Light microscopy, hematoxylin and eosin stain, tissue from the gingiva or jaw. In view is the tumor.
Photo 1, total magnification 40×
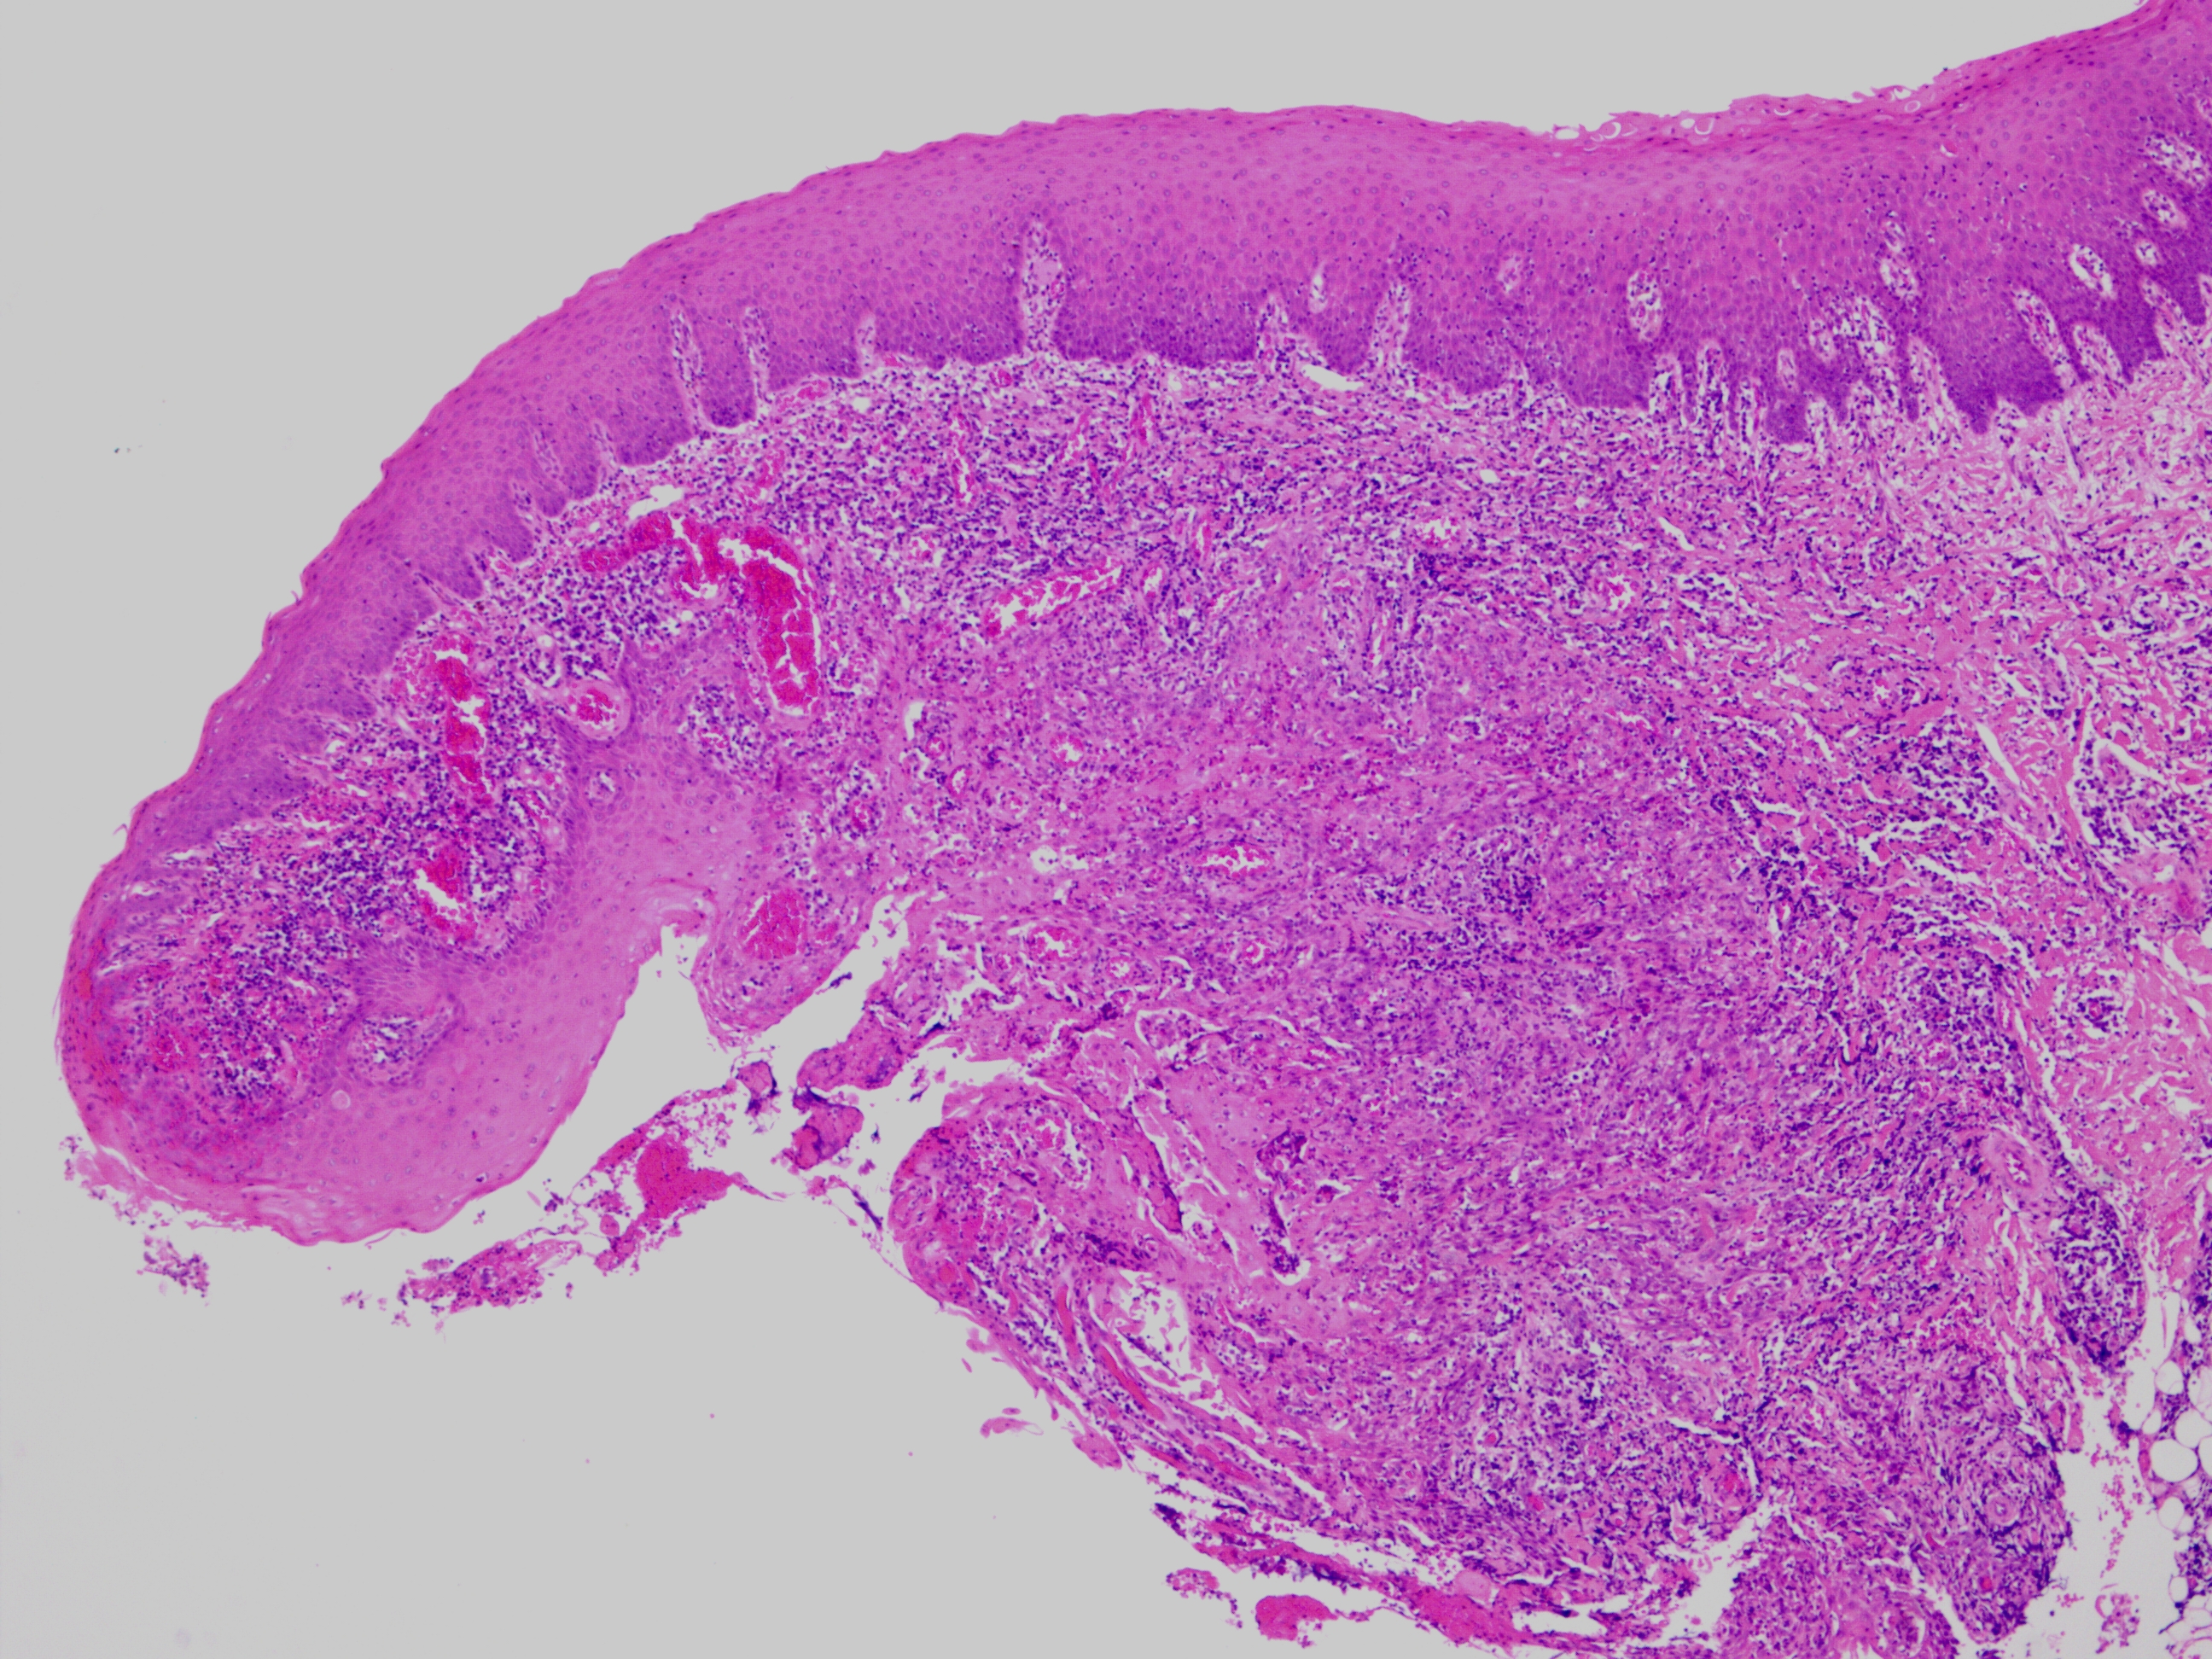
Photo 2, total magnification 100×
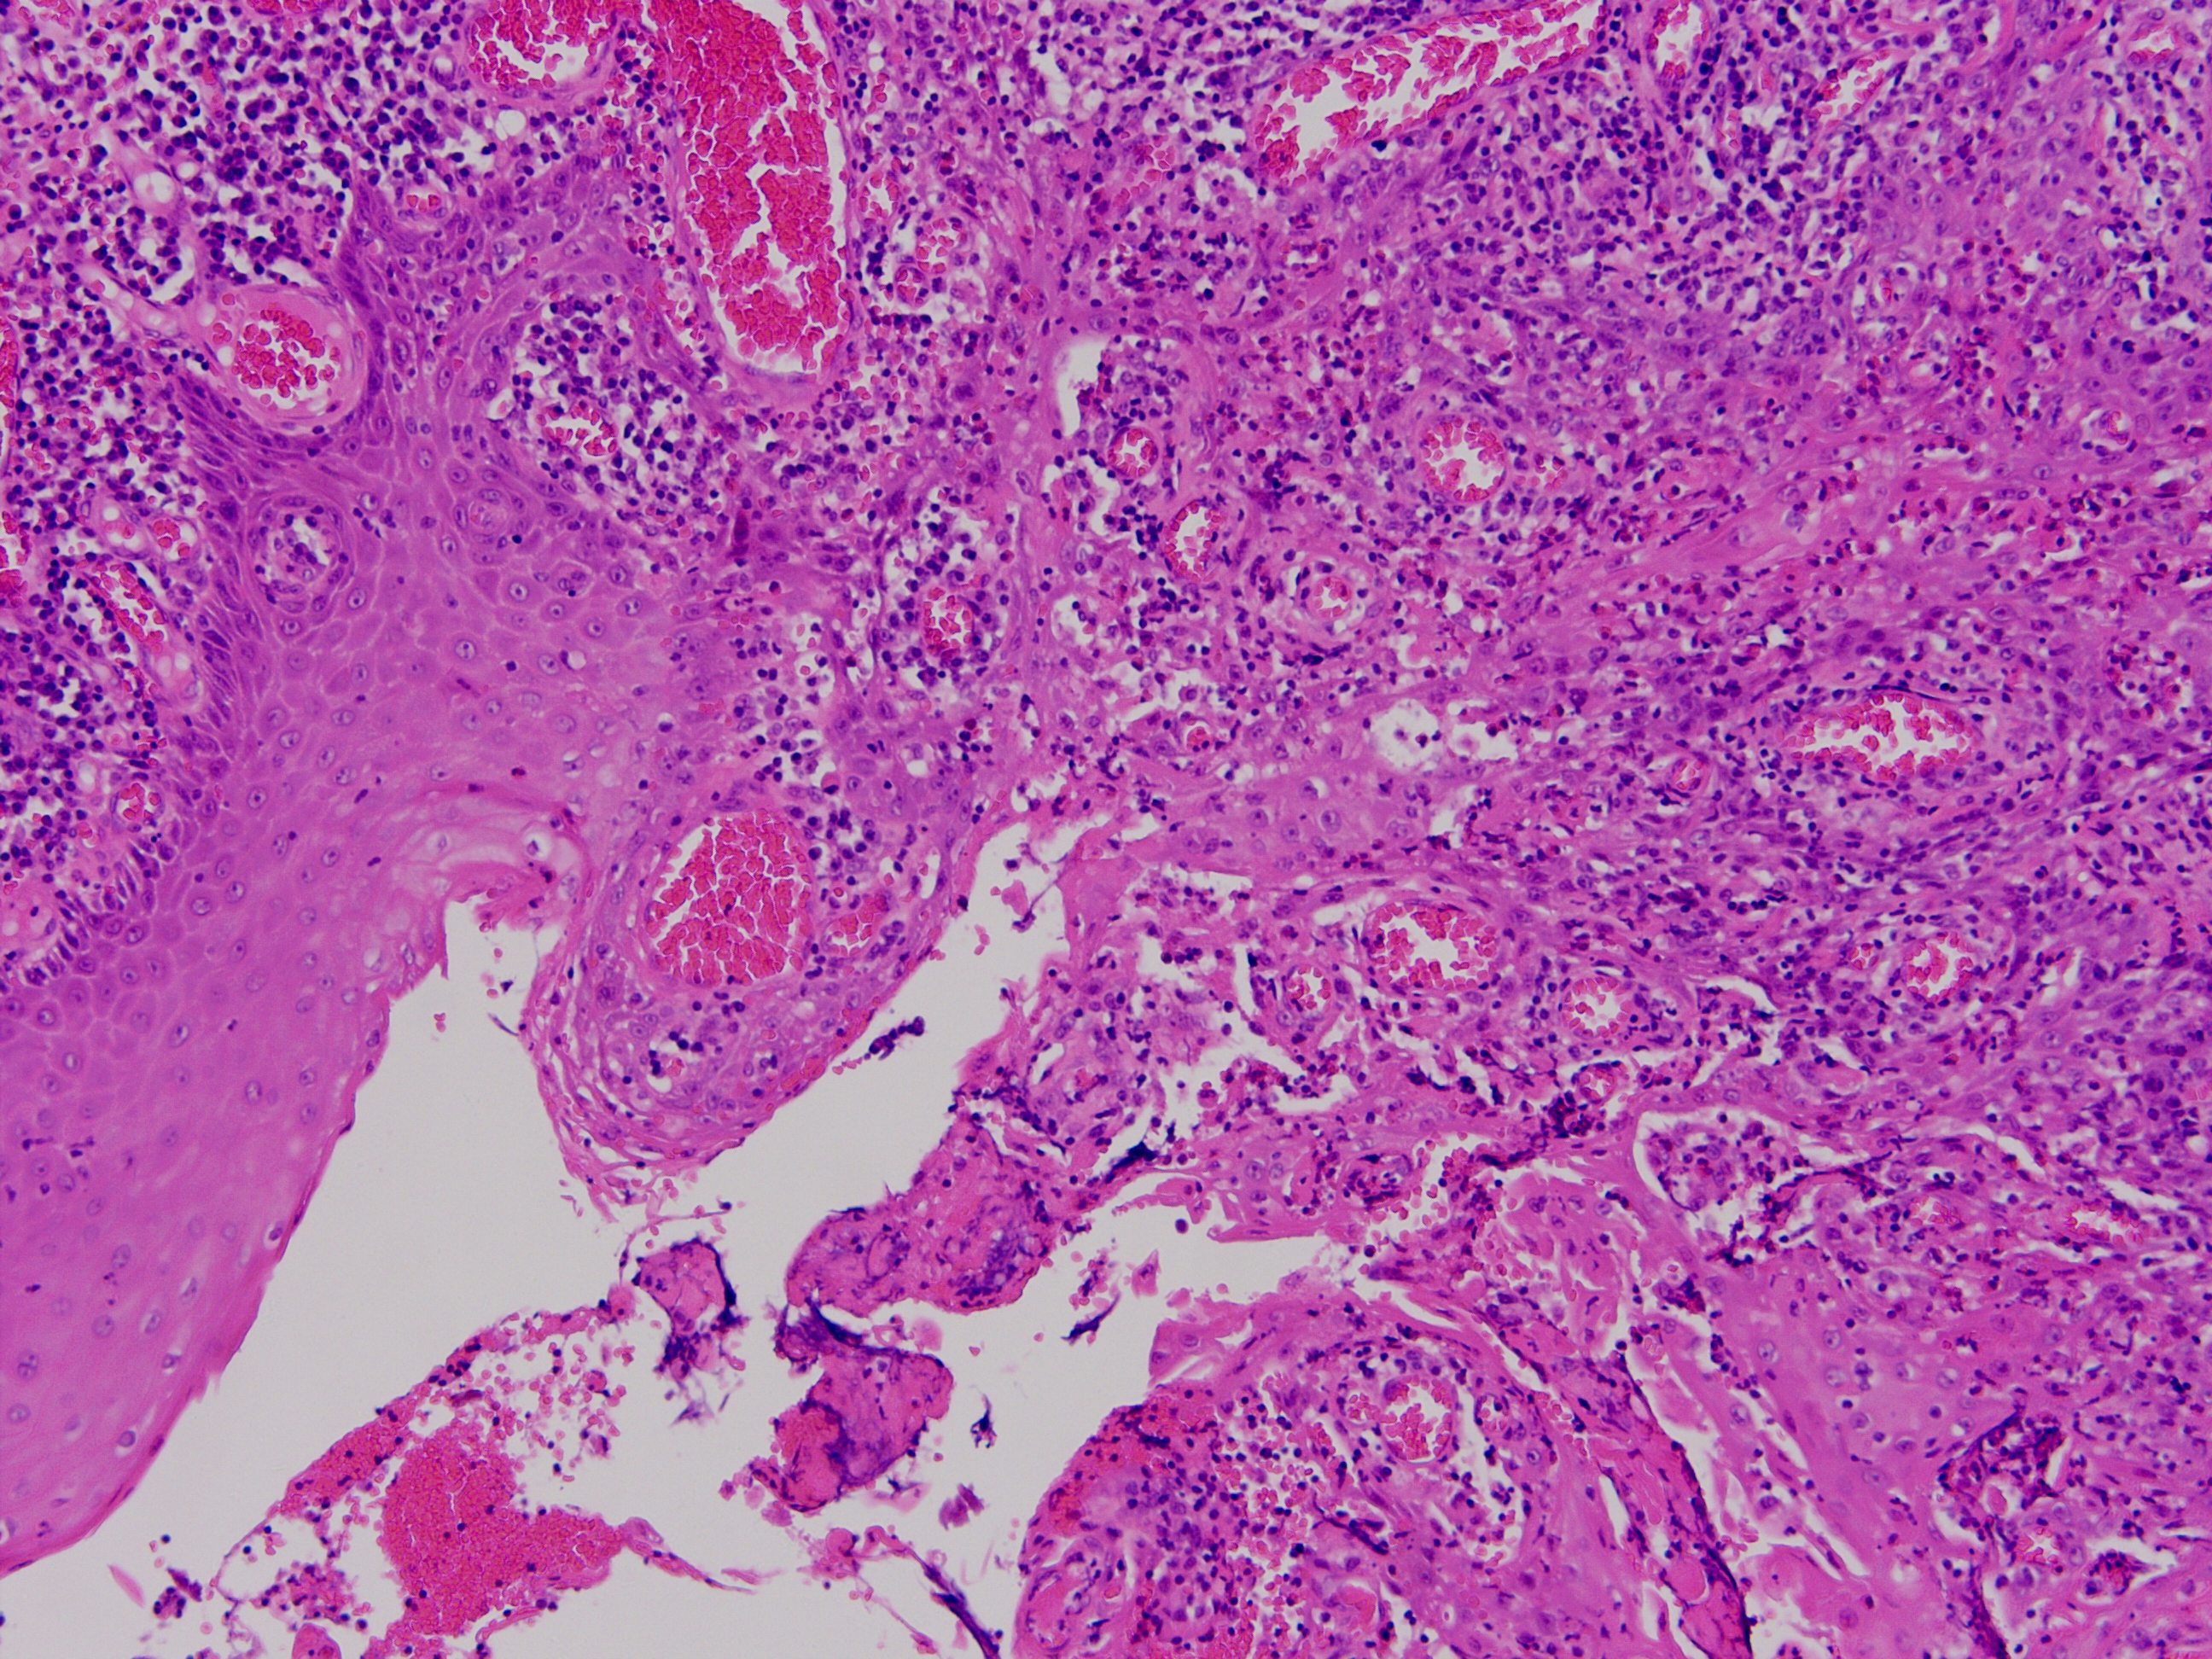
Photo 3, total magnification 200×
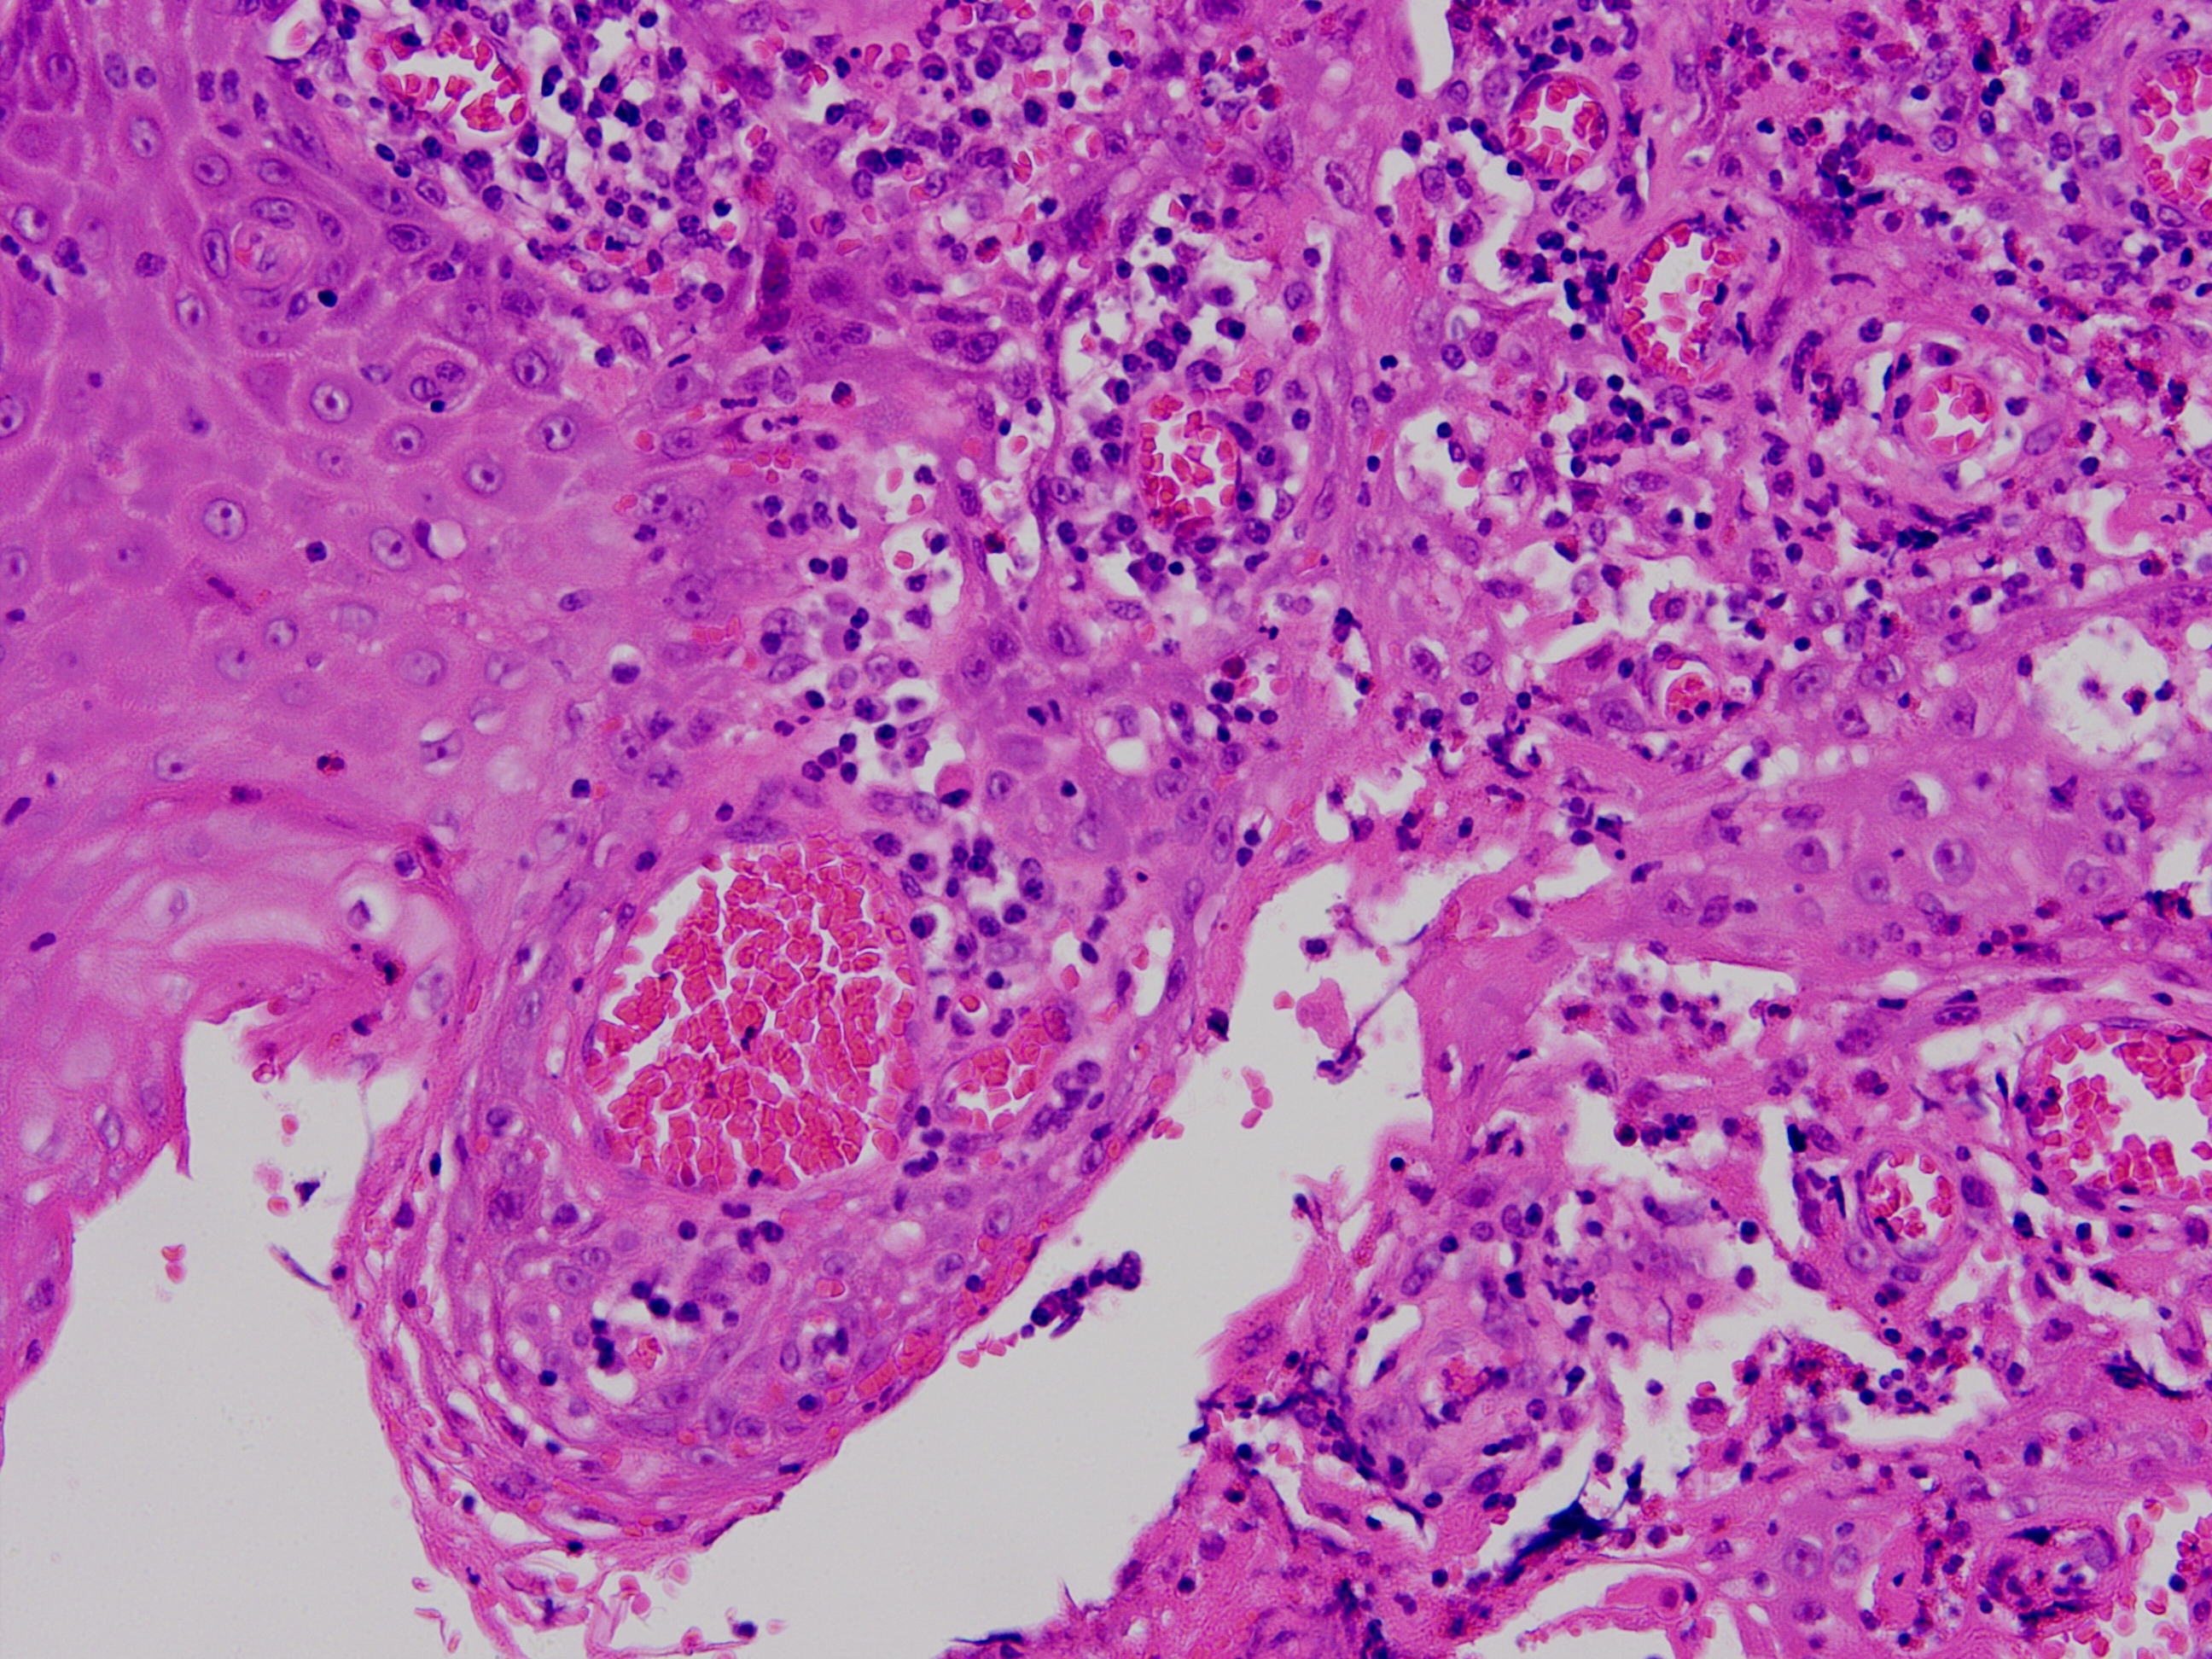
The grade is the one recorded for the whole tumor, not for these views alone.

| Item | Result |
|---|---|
| Diagnosis | oral squamous cell carcinoma |
| Tumor differentiation | moderately differentiated |